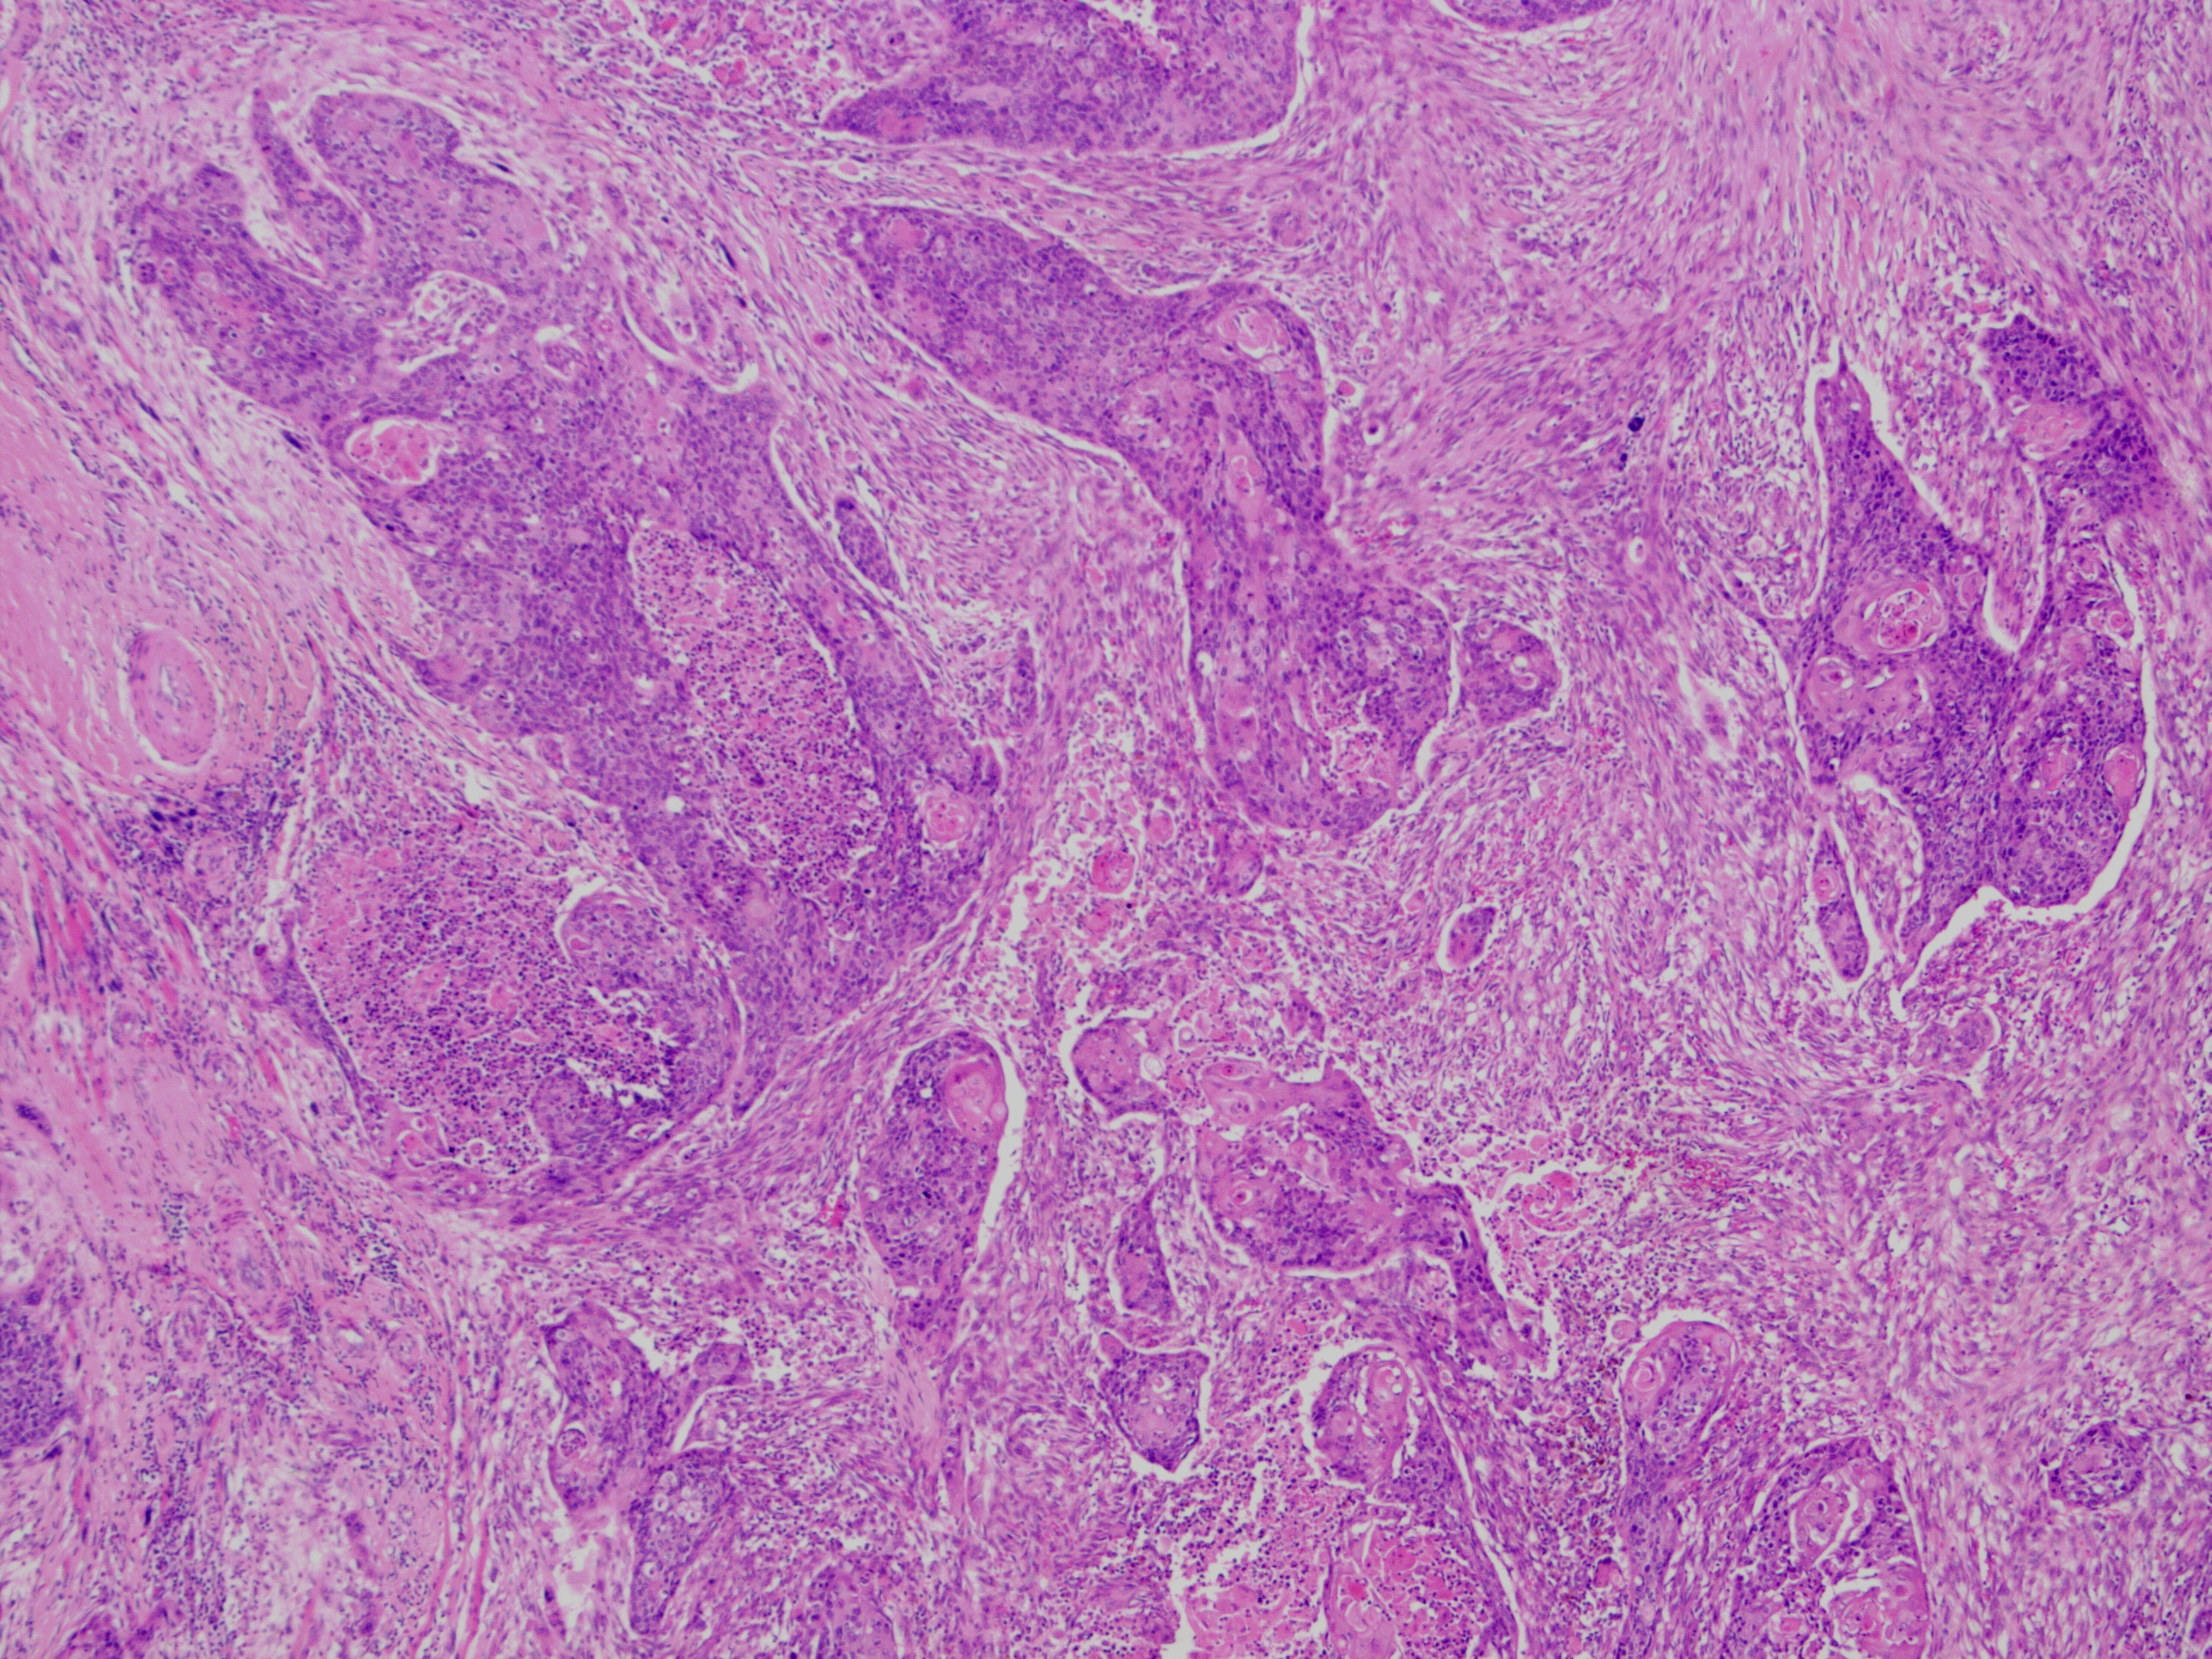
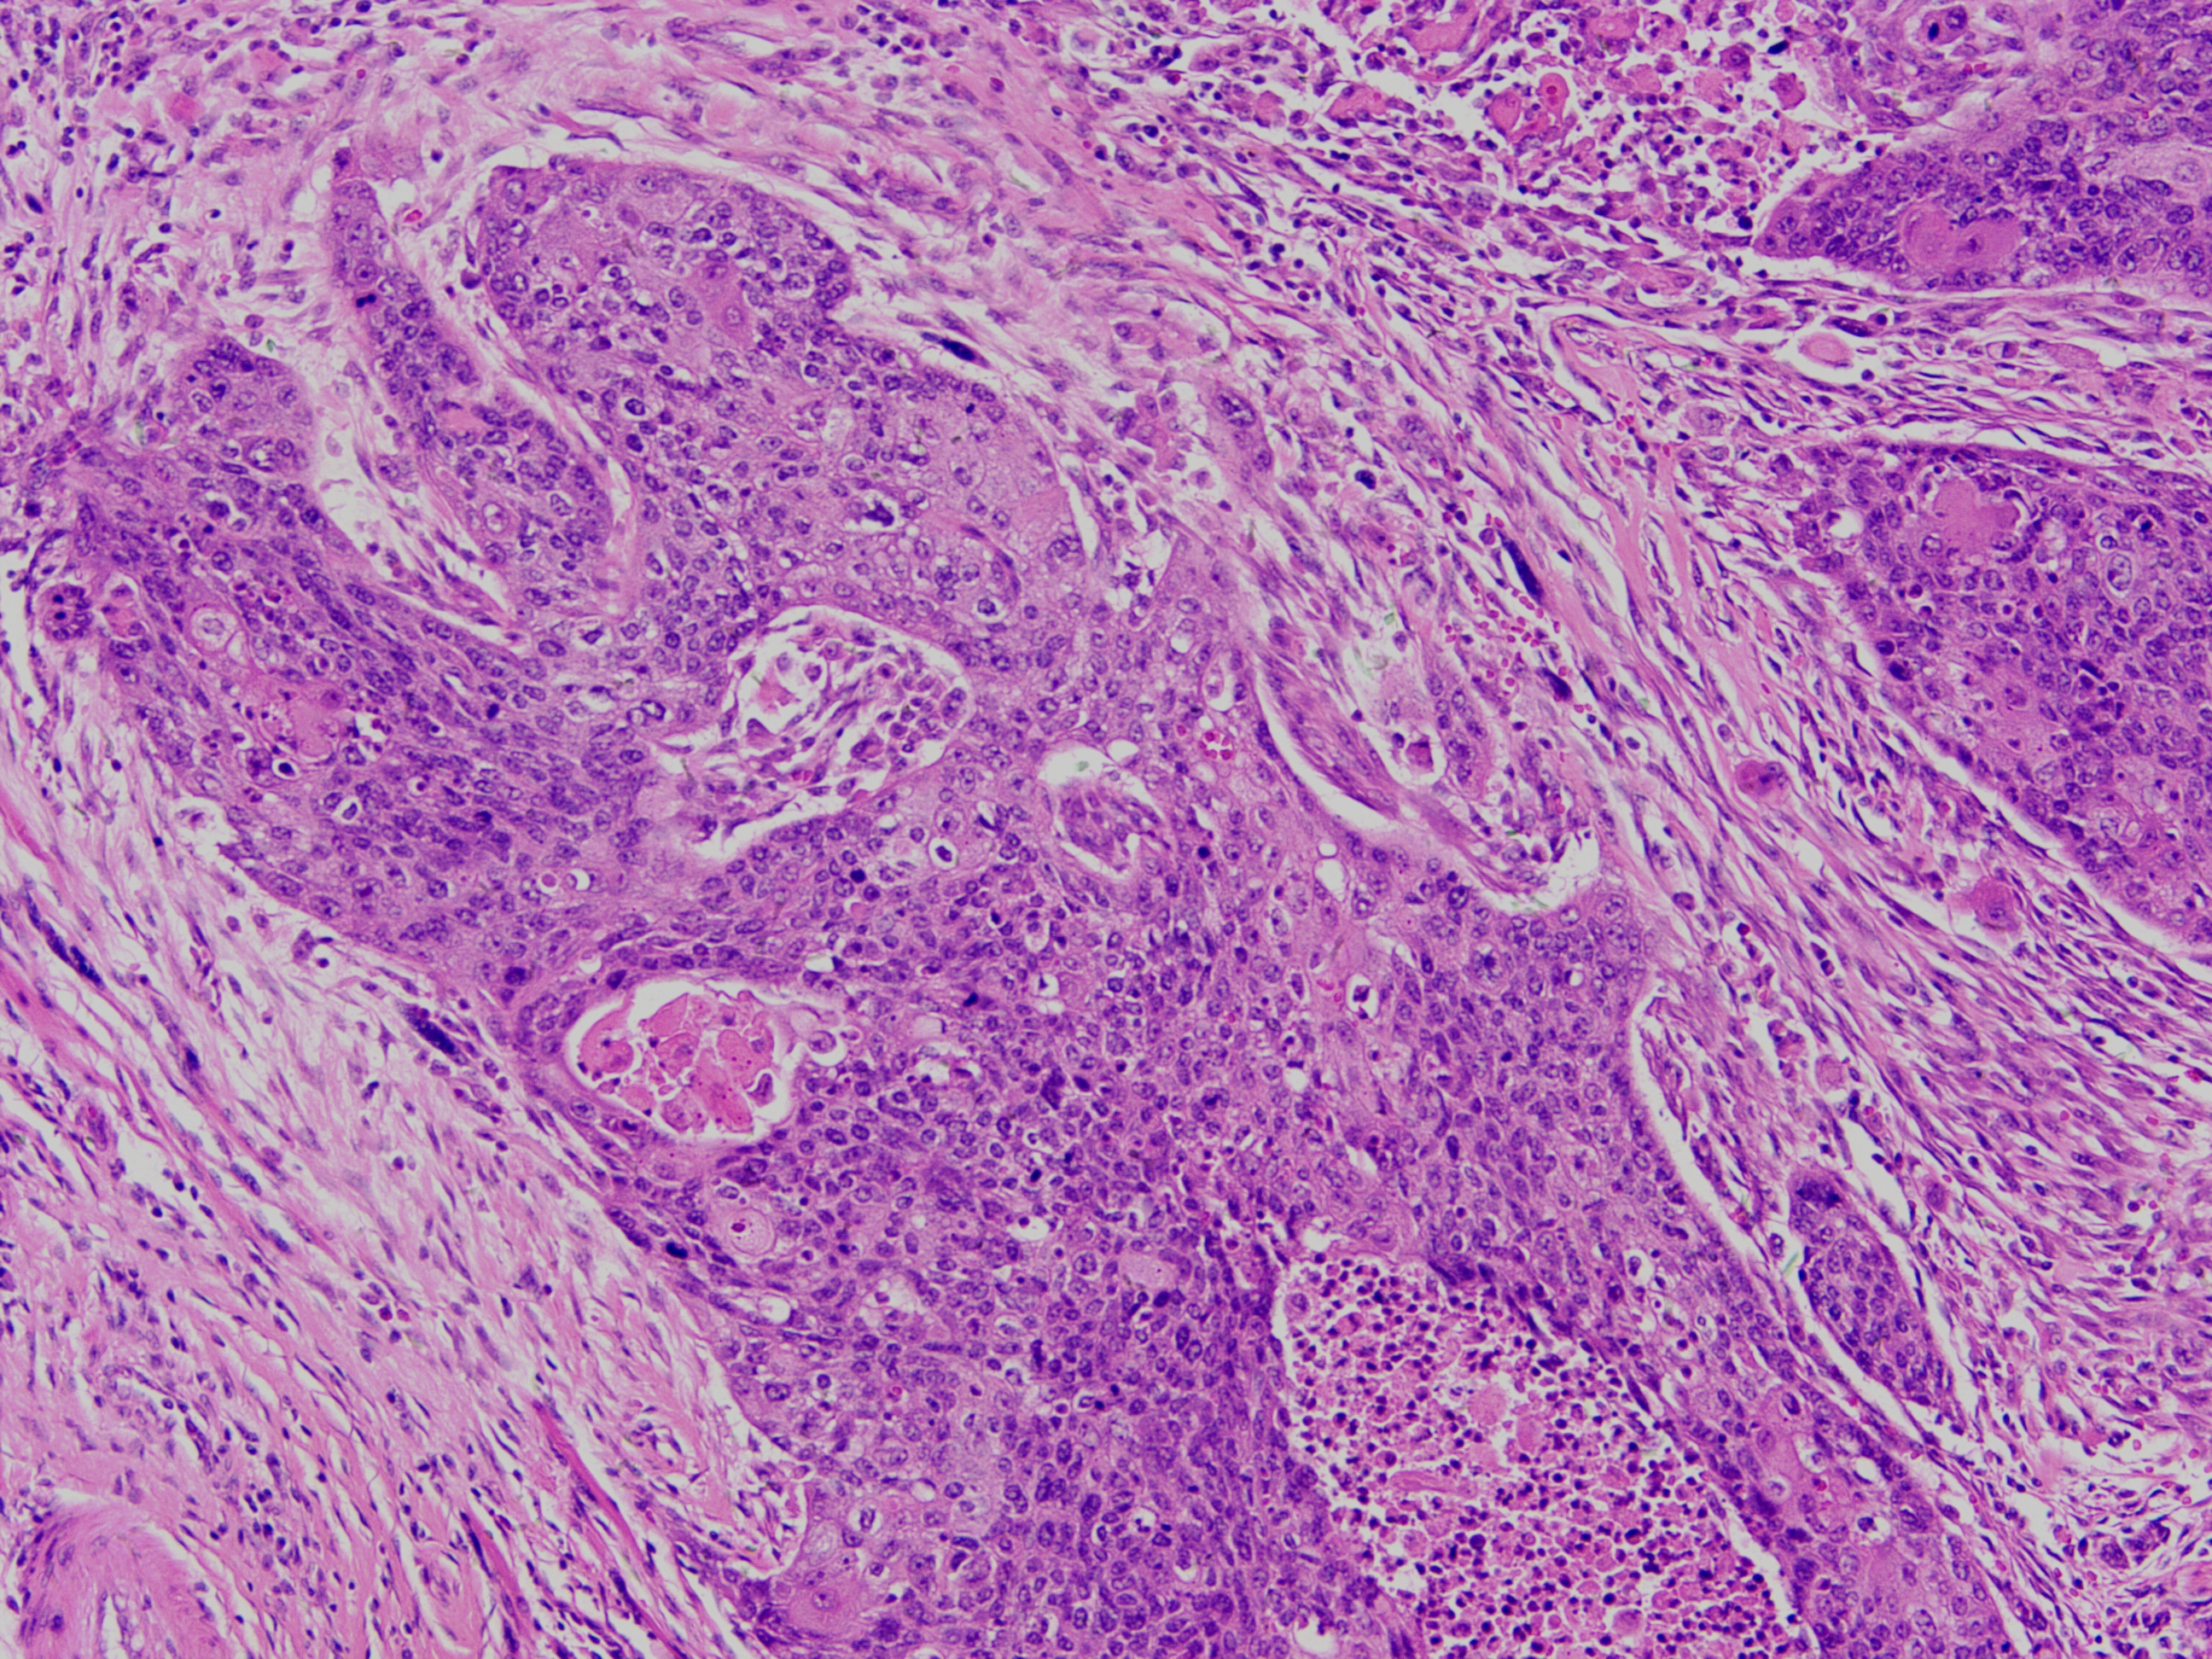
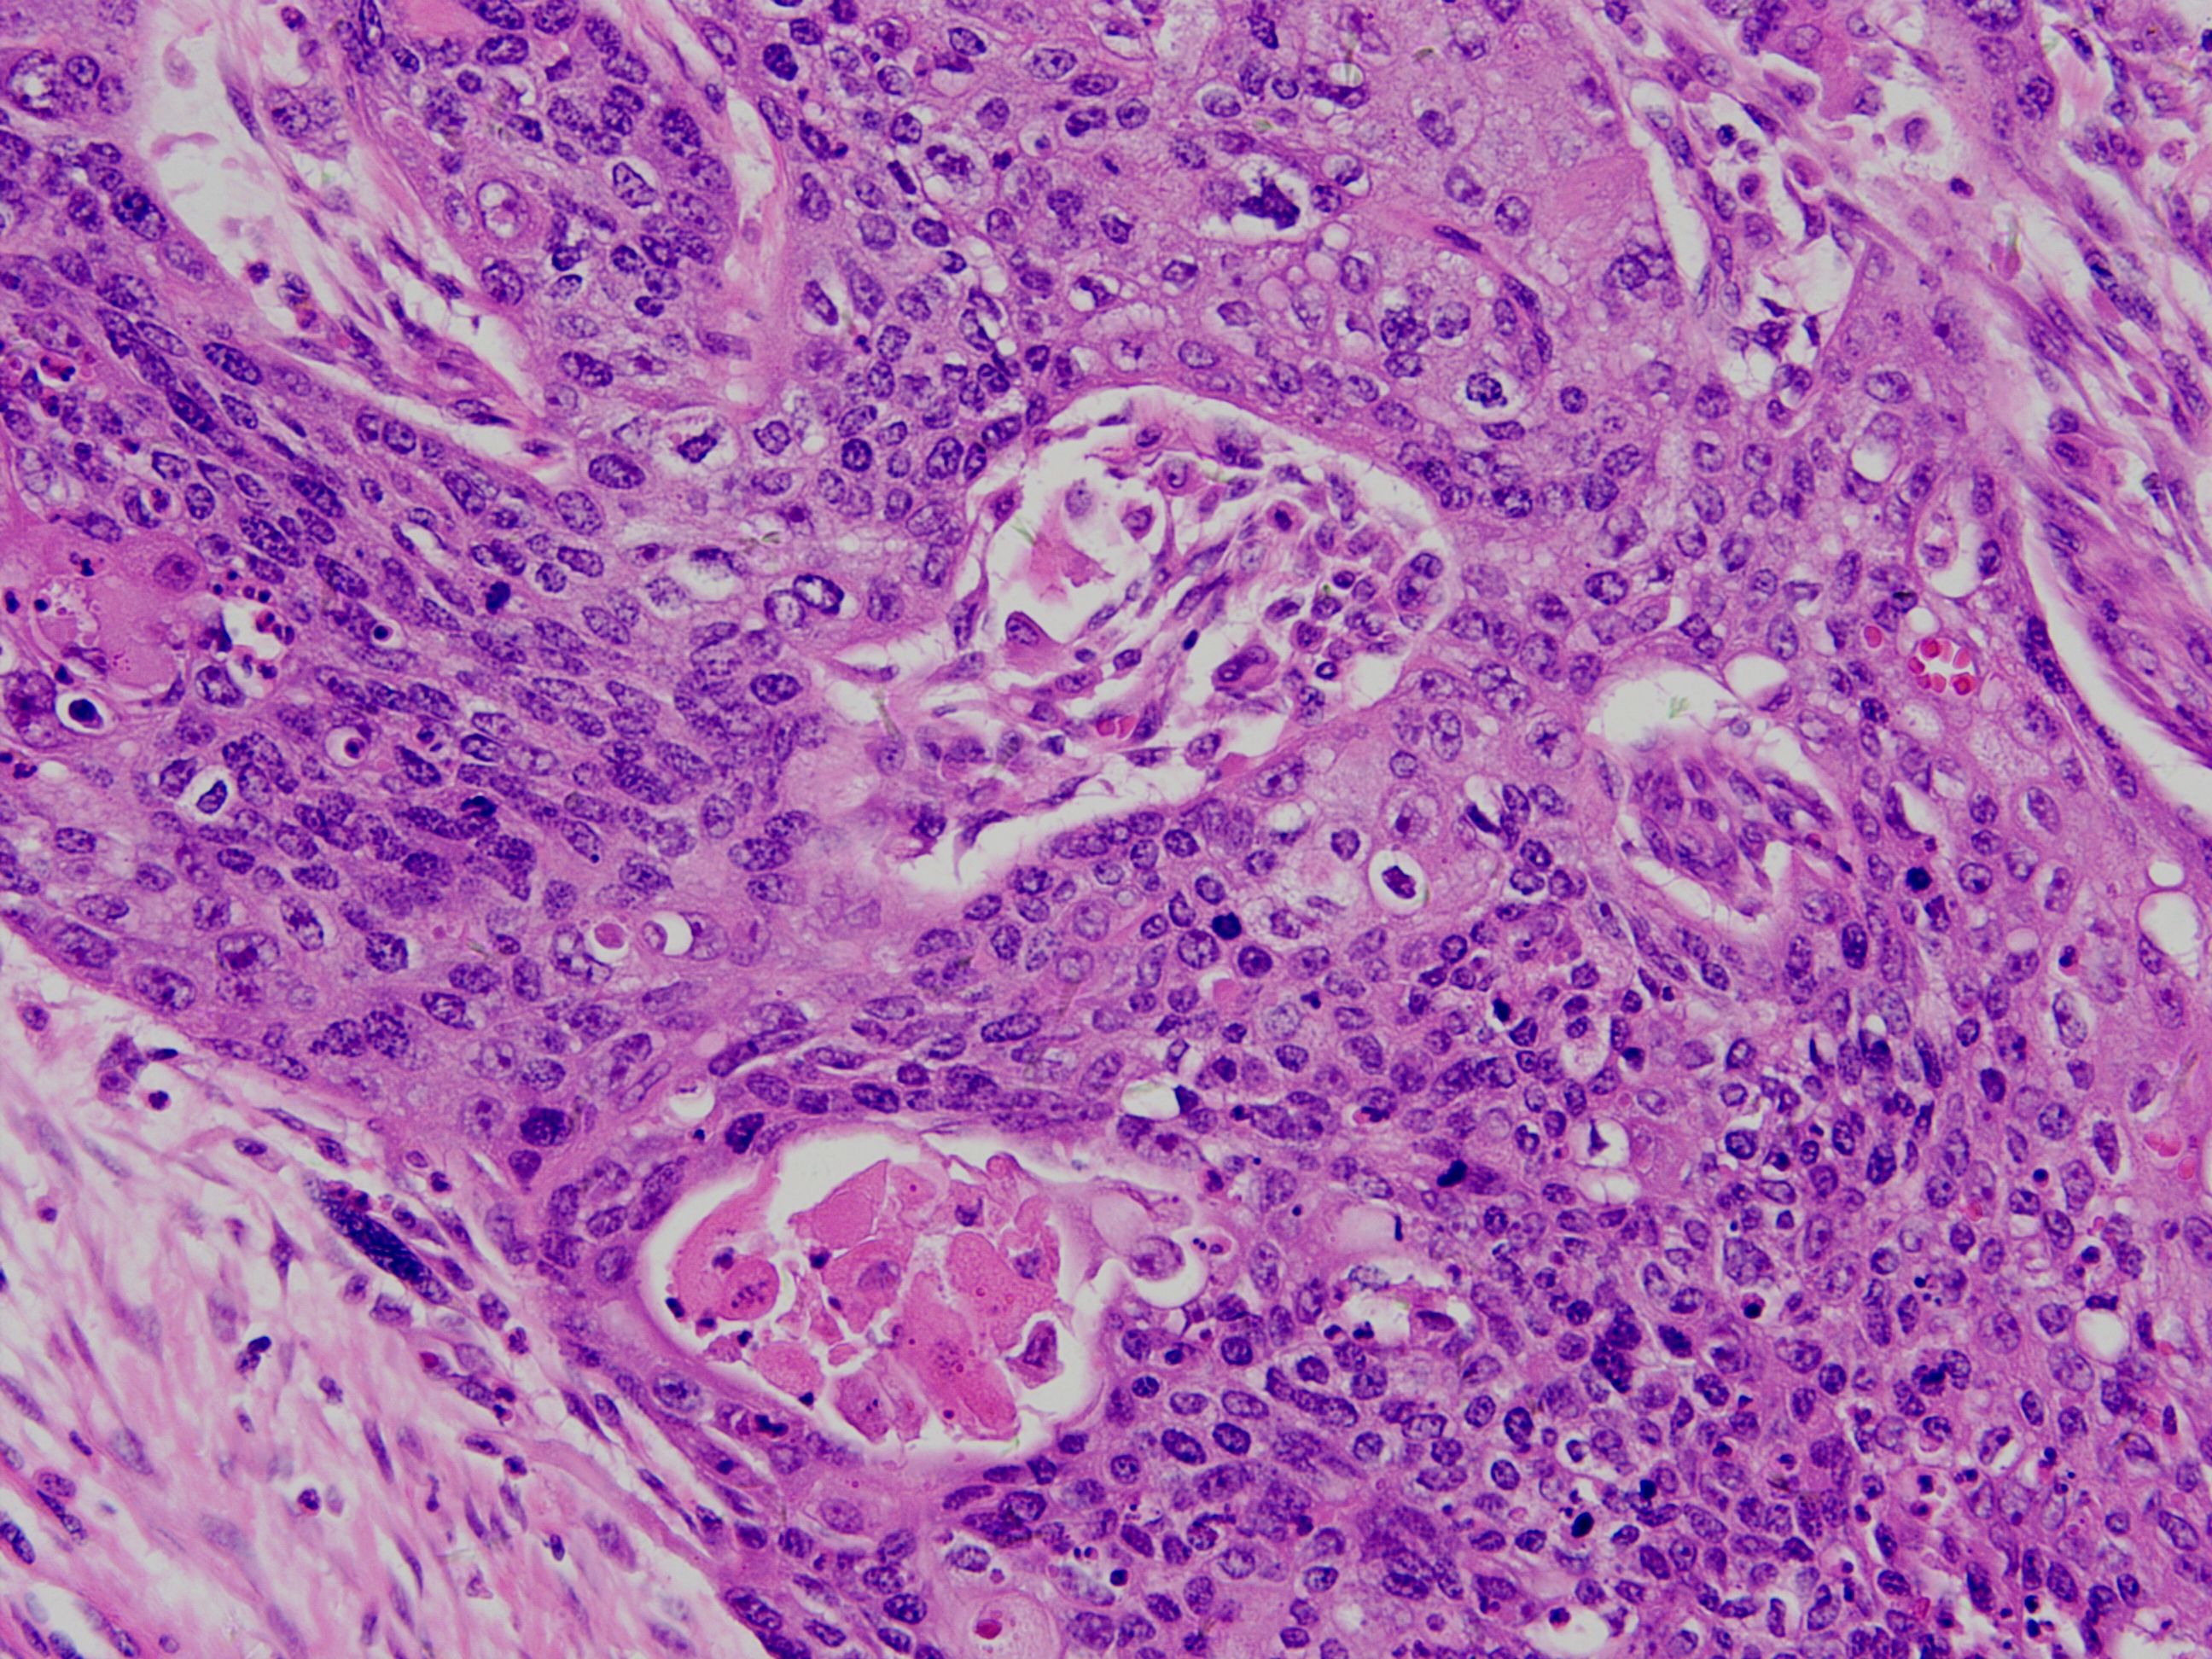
Light microscopy, hematoxylin and eosin stain, tissue from the tongue. In view is the lesion with objectives of 4×, 10× and 20×, in that order.
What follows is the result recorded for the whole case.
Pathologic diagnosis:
Squamous cell carcinoma, moderately differentiated.